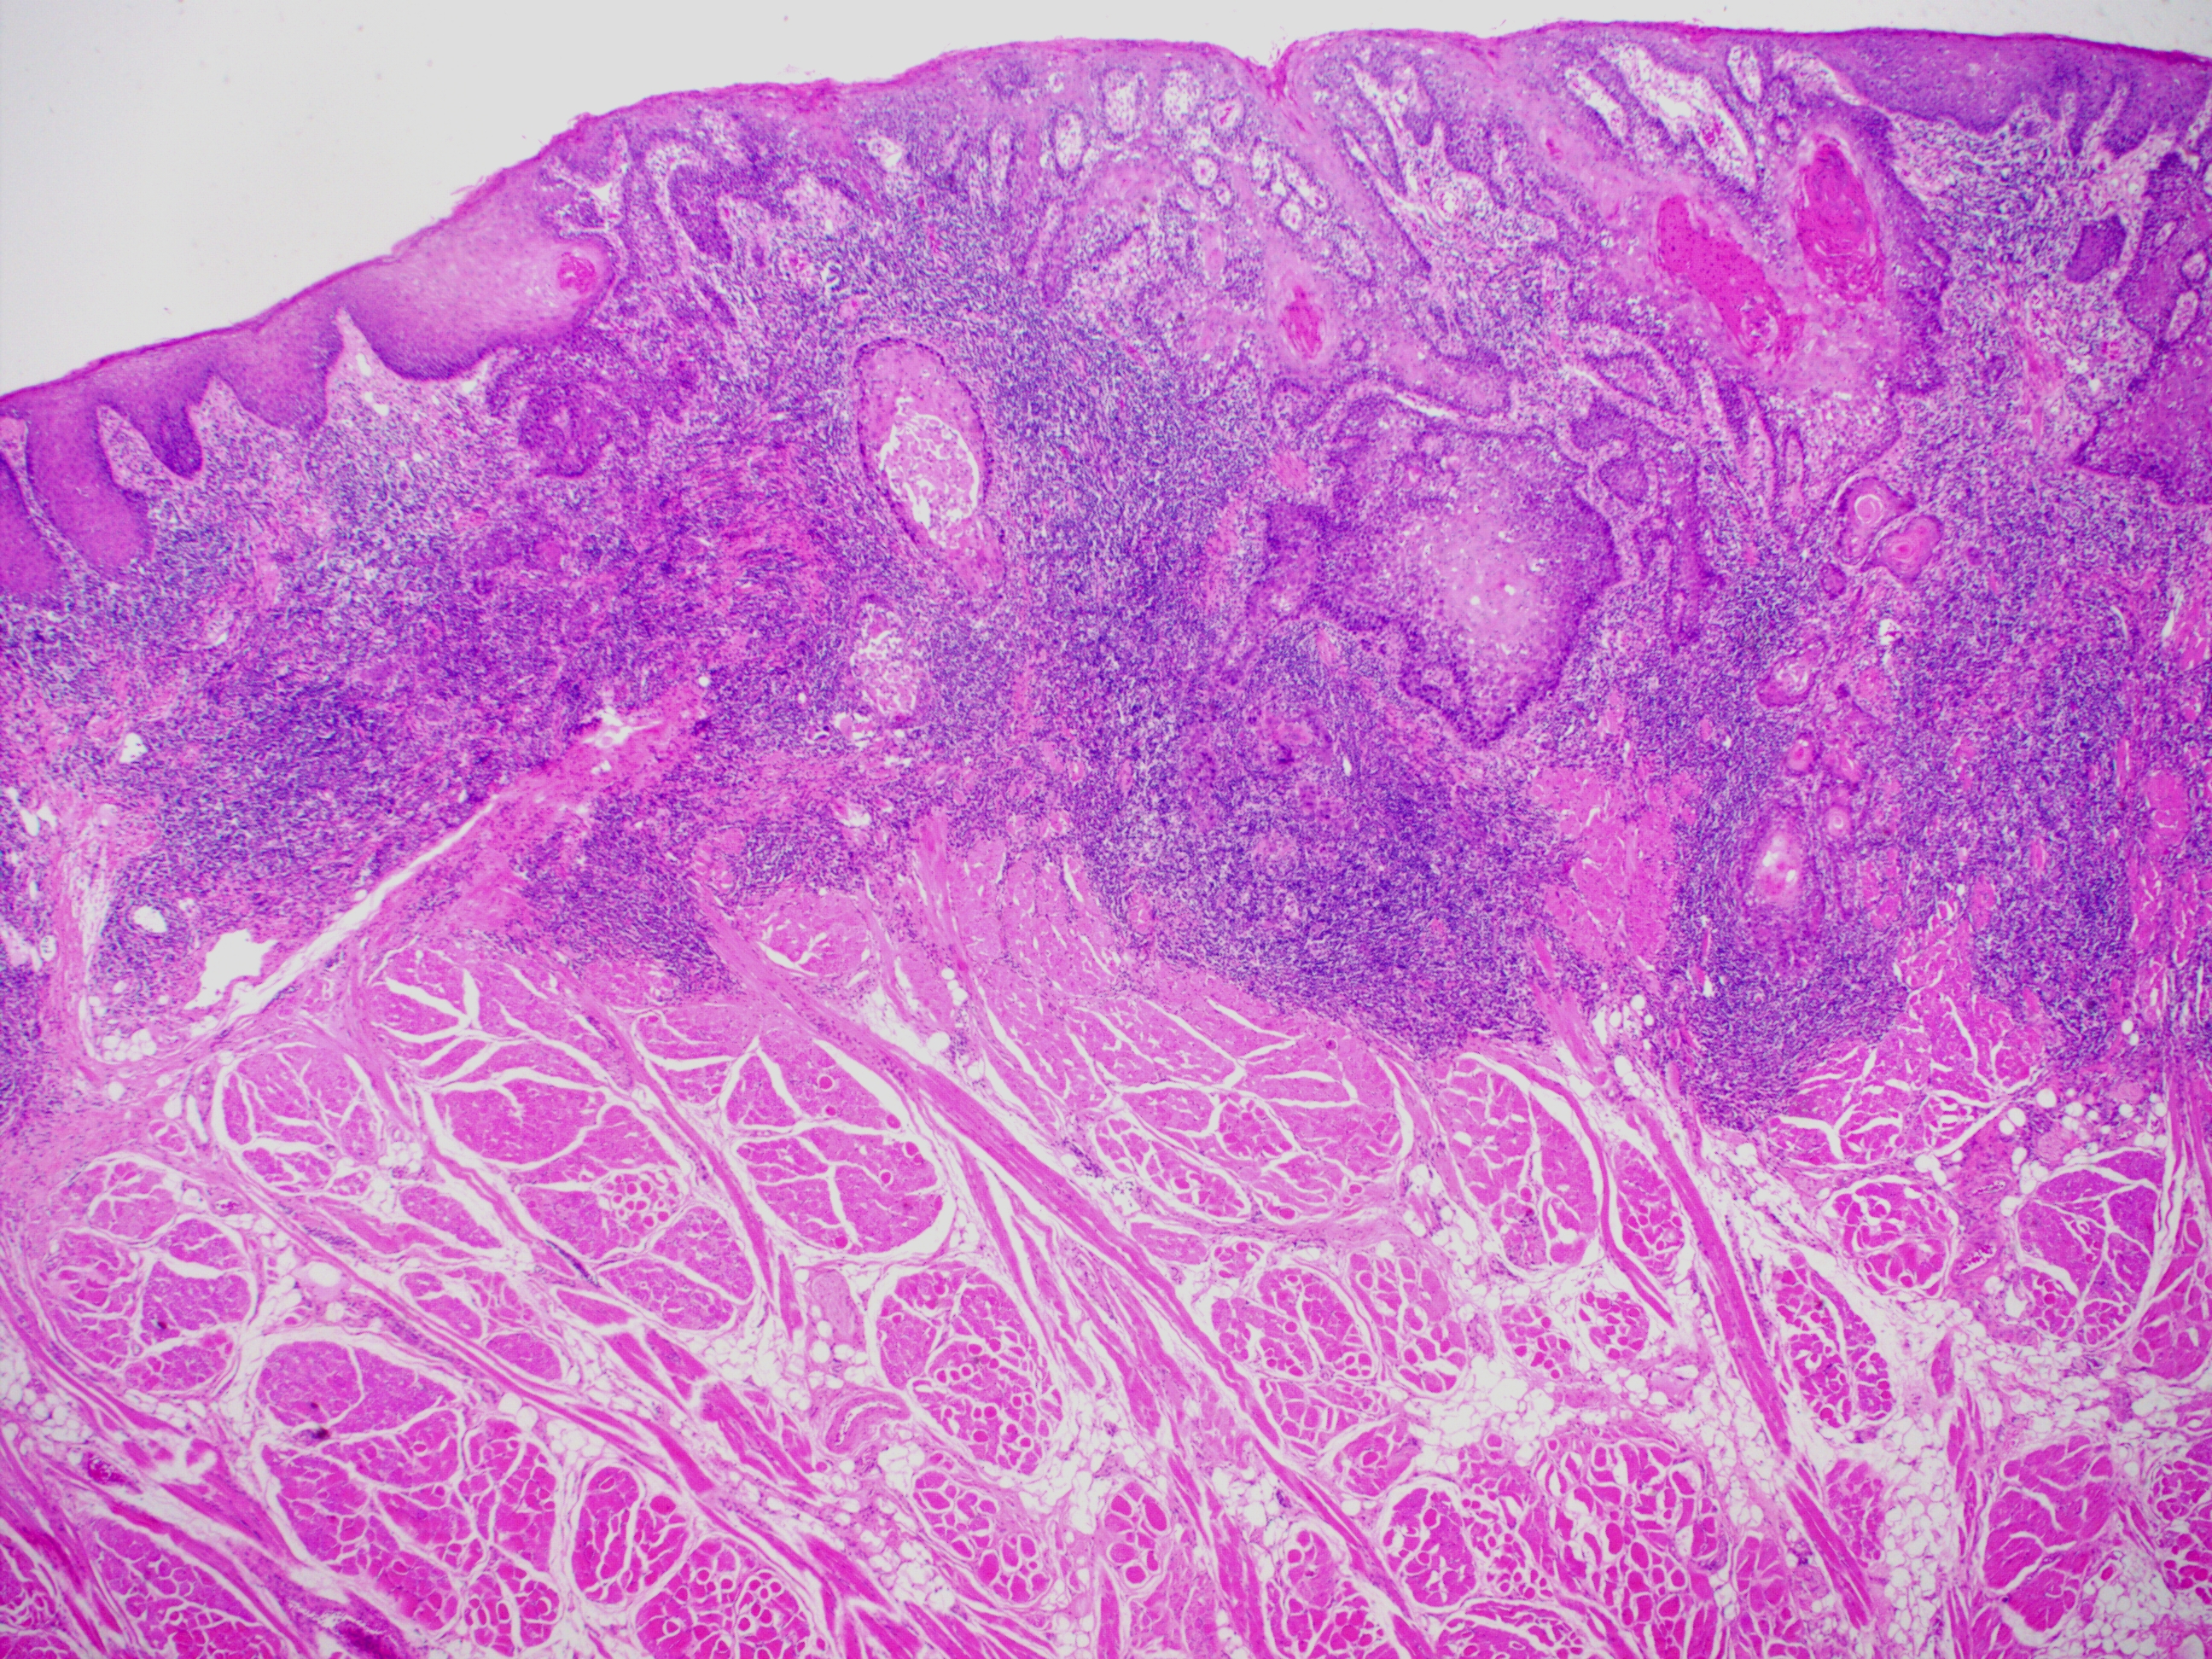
View 1: 2× objective.
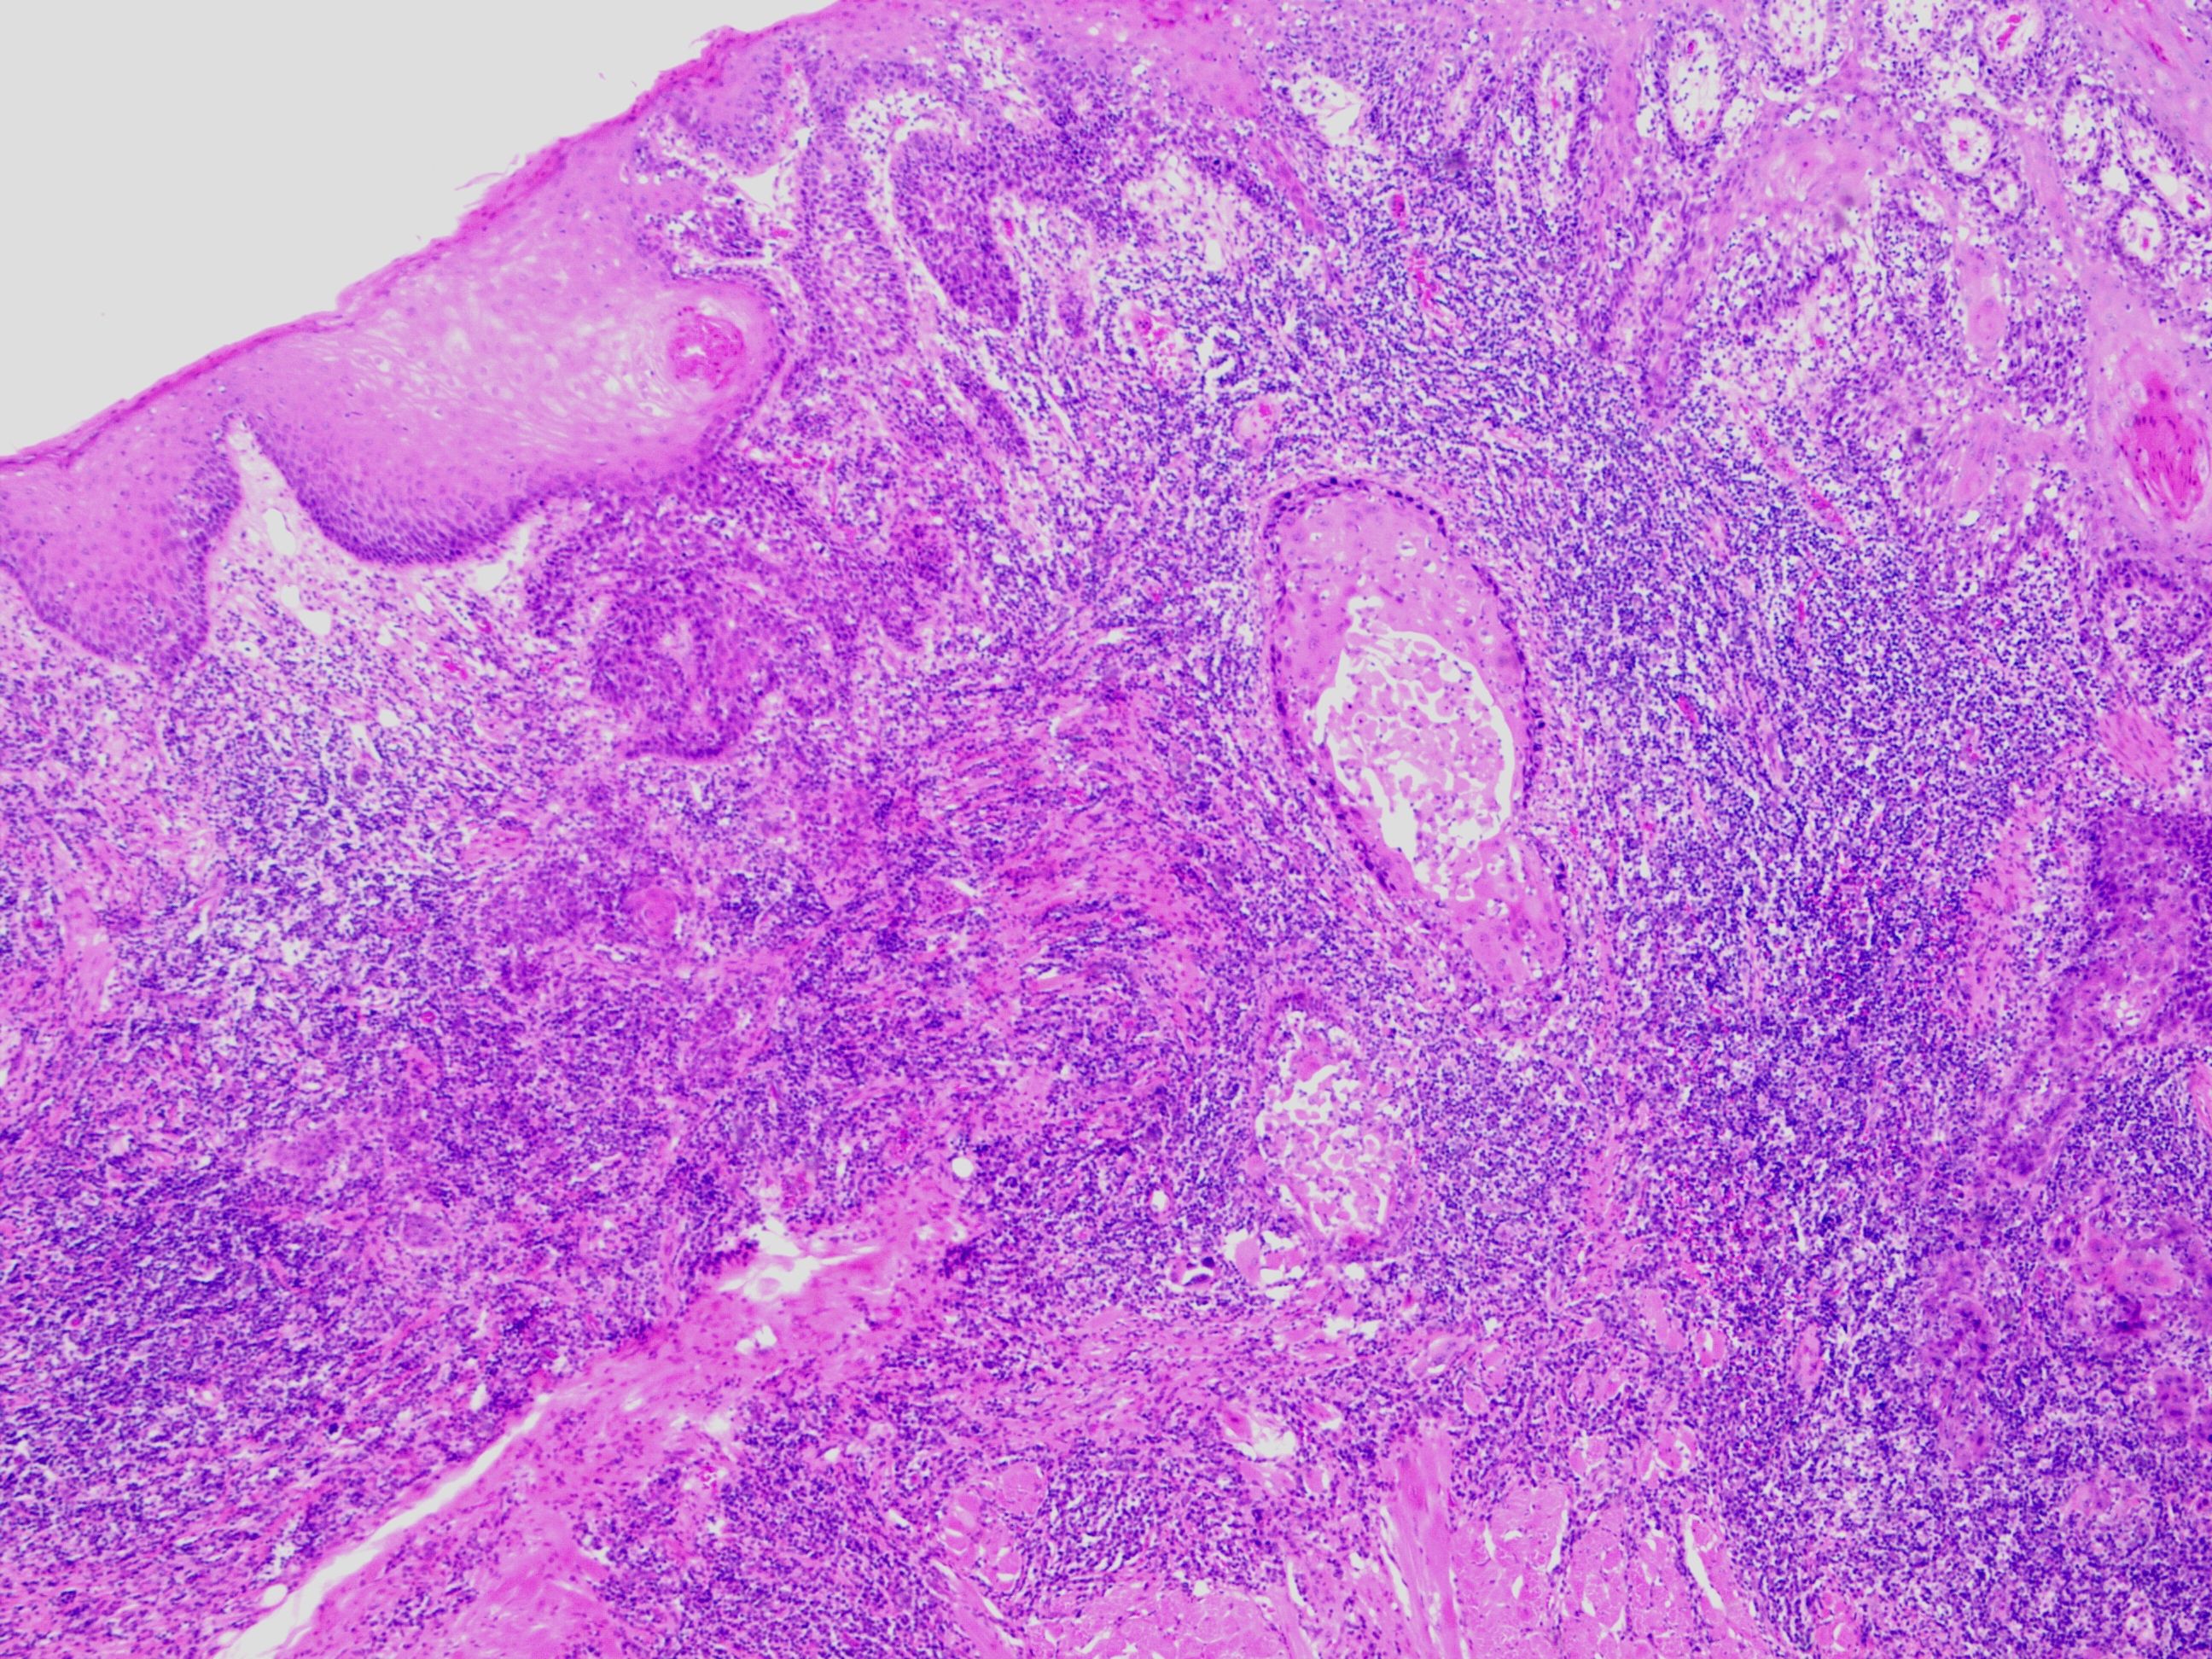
View 2: 4× objective.
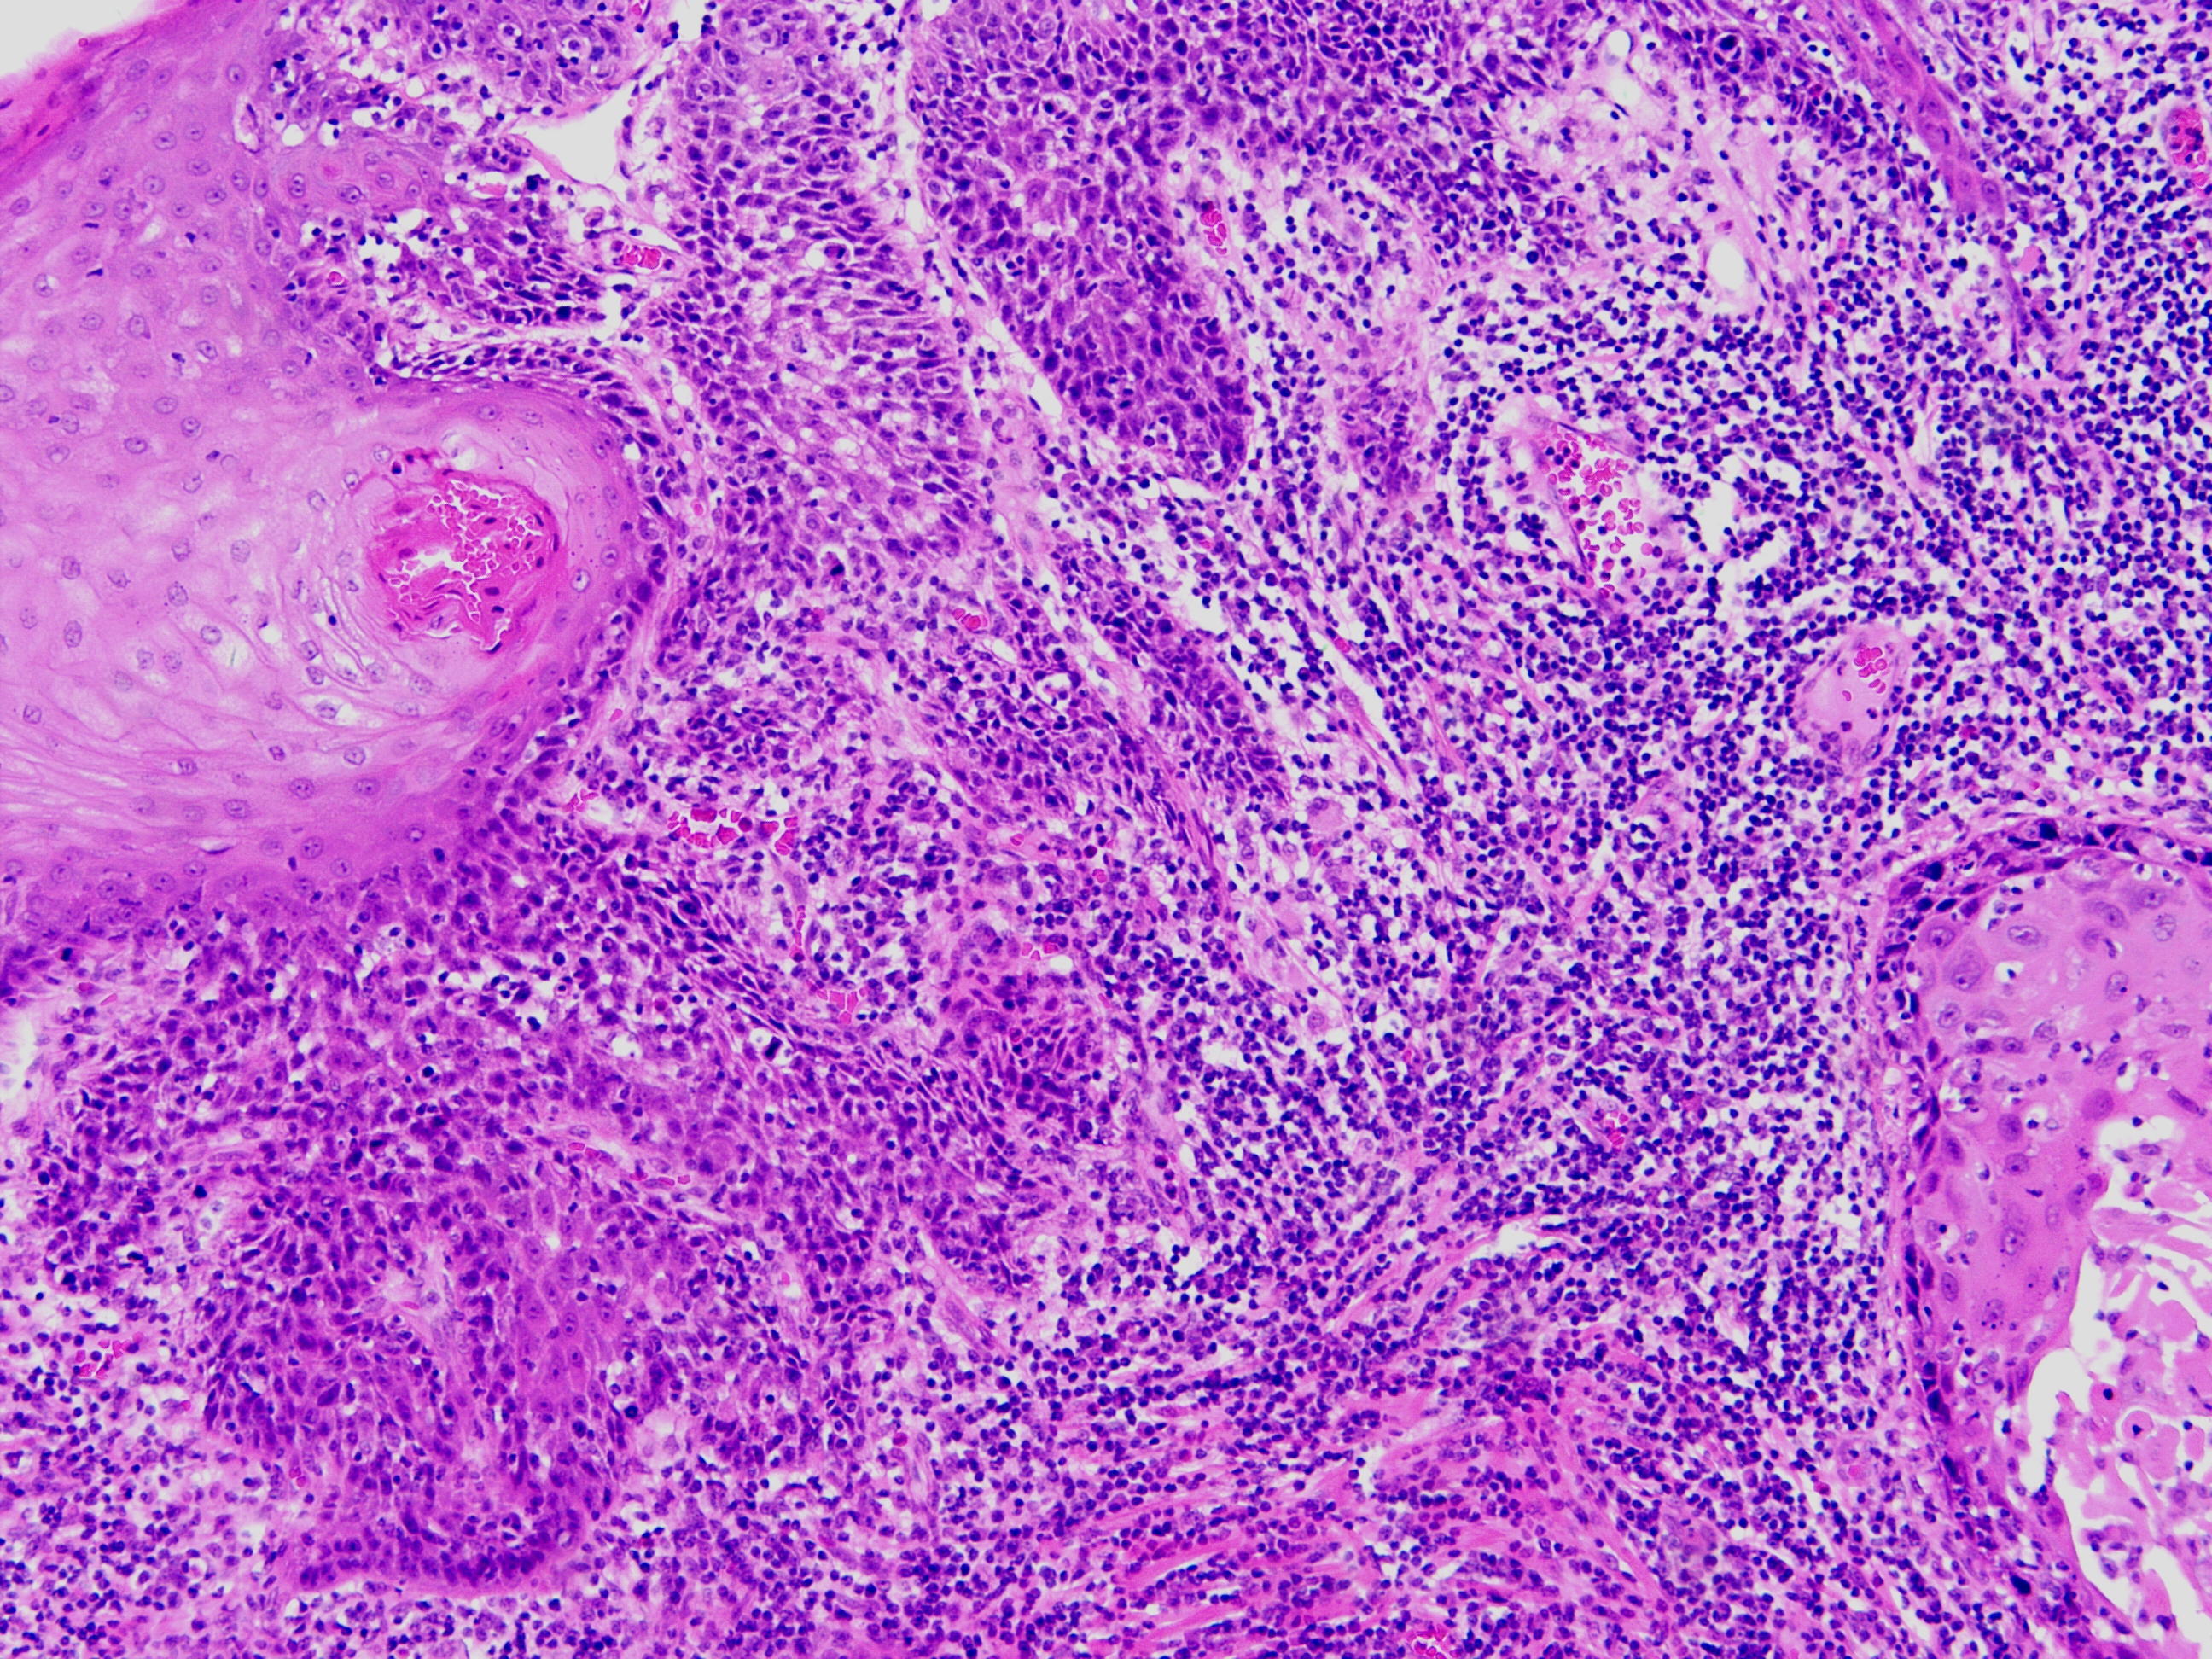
View 3: 10× objective.
H&E section from the tongue showing the lesion.
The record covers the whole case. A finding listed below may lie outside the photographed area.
Diagnosis: squamous cell carcinoma
Tumor differentiation: moderately differentiated
Vascular invasion: none recorded
Perineural invasion (PNI): none recorded
Lymph node metastasis: none recorded
Resection margin: clear of tumor